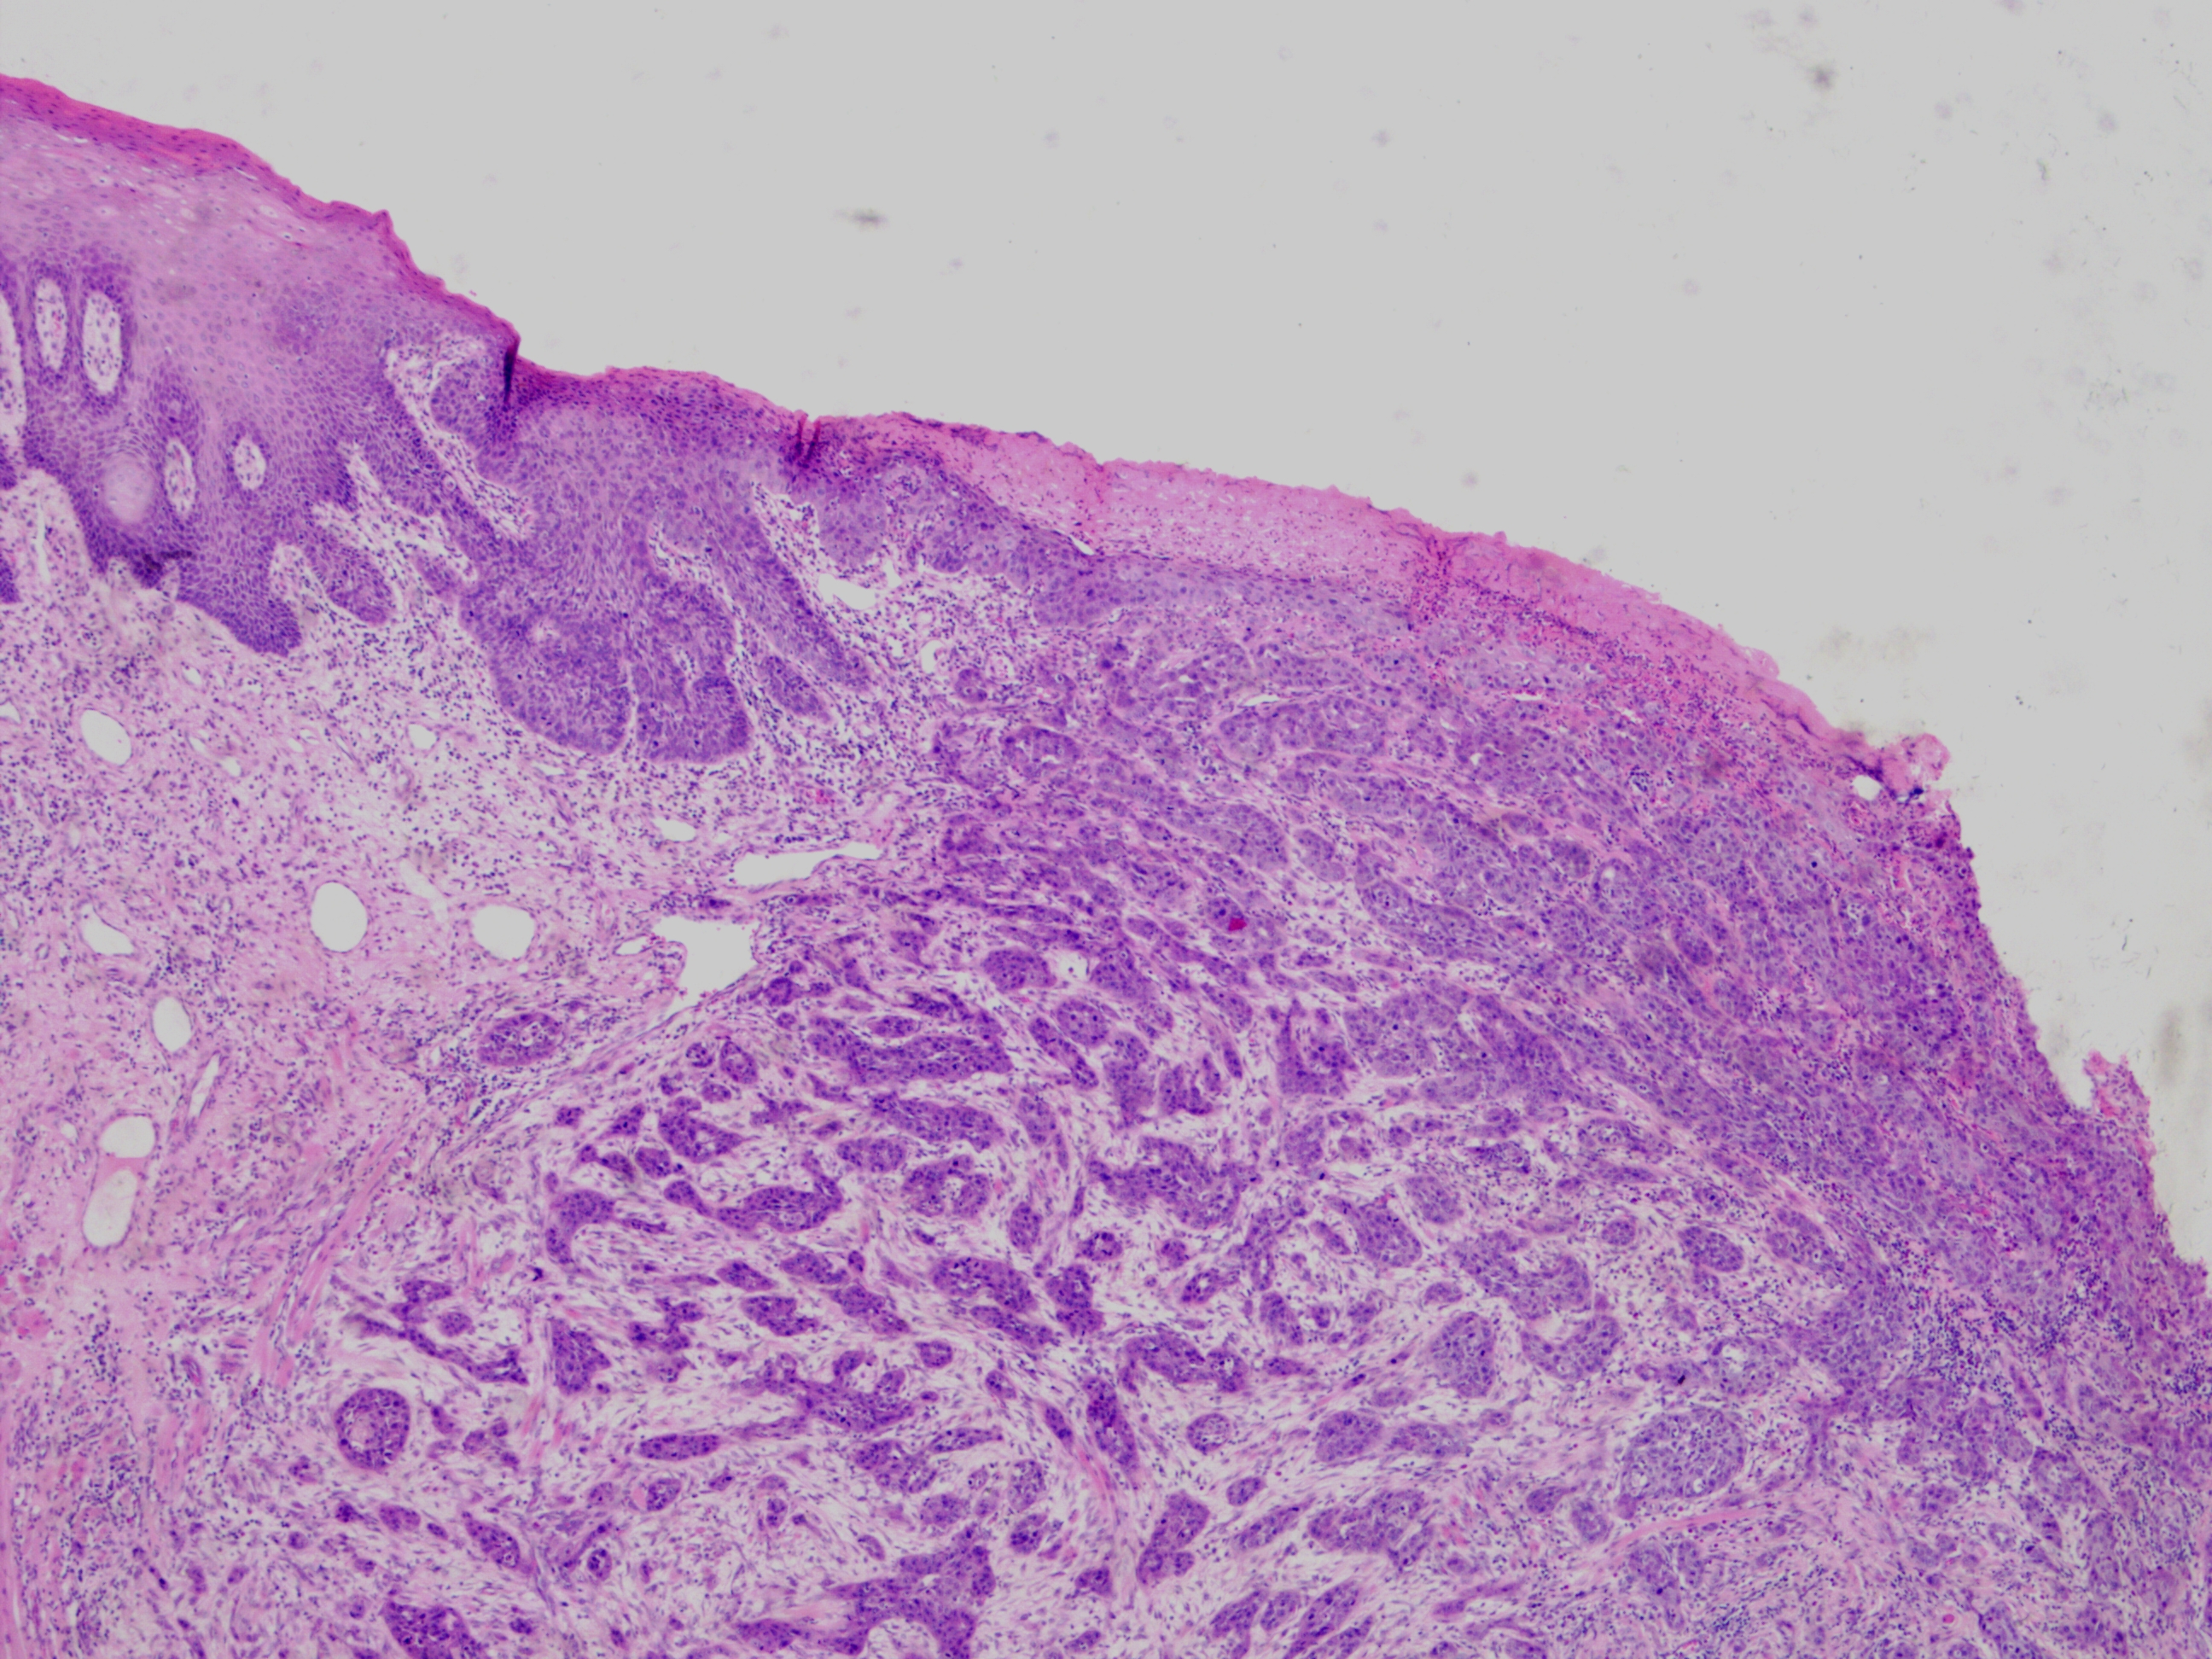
View 1: 4× objective.
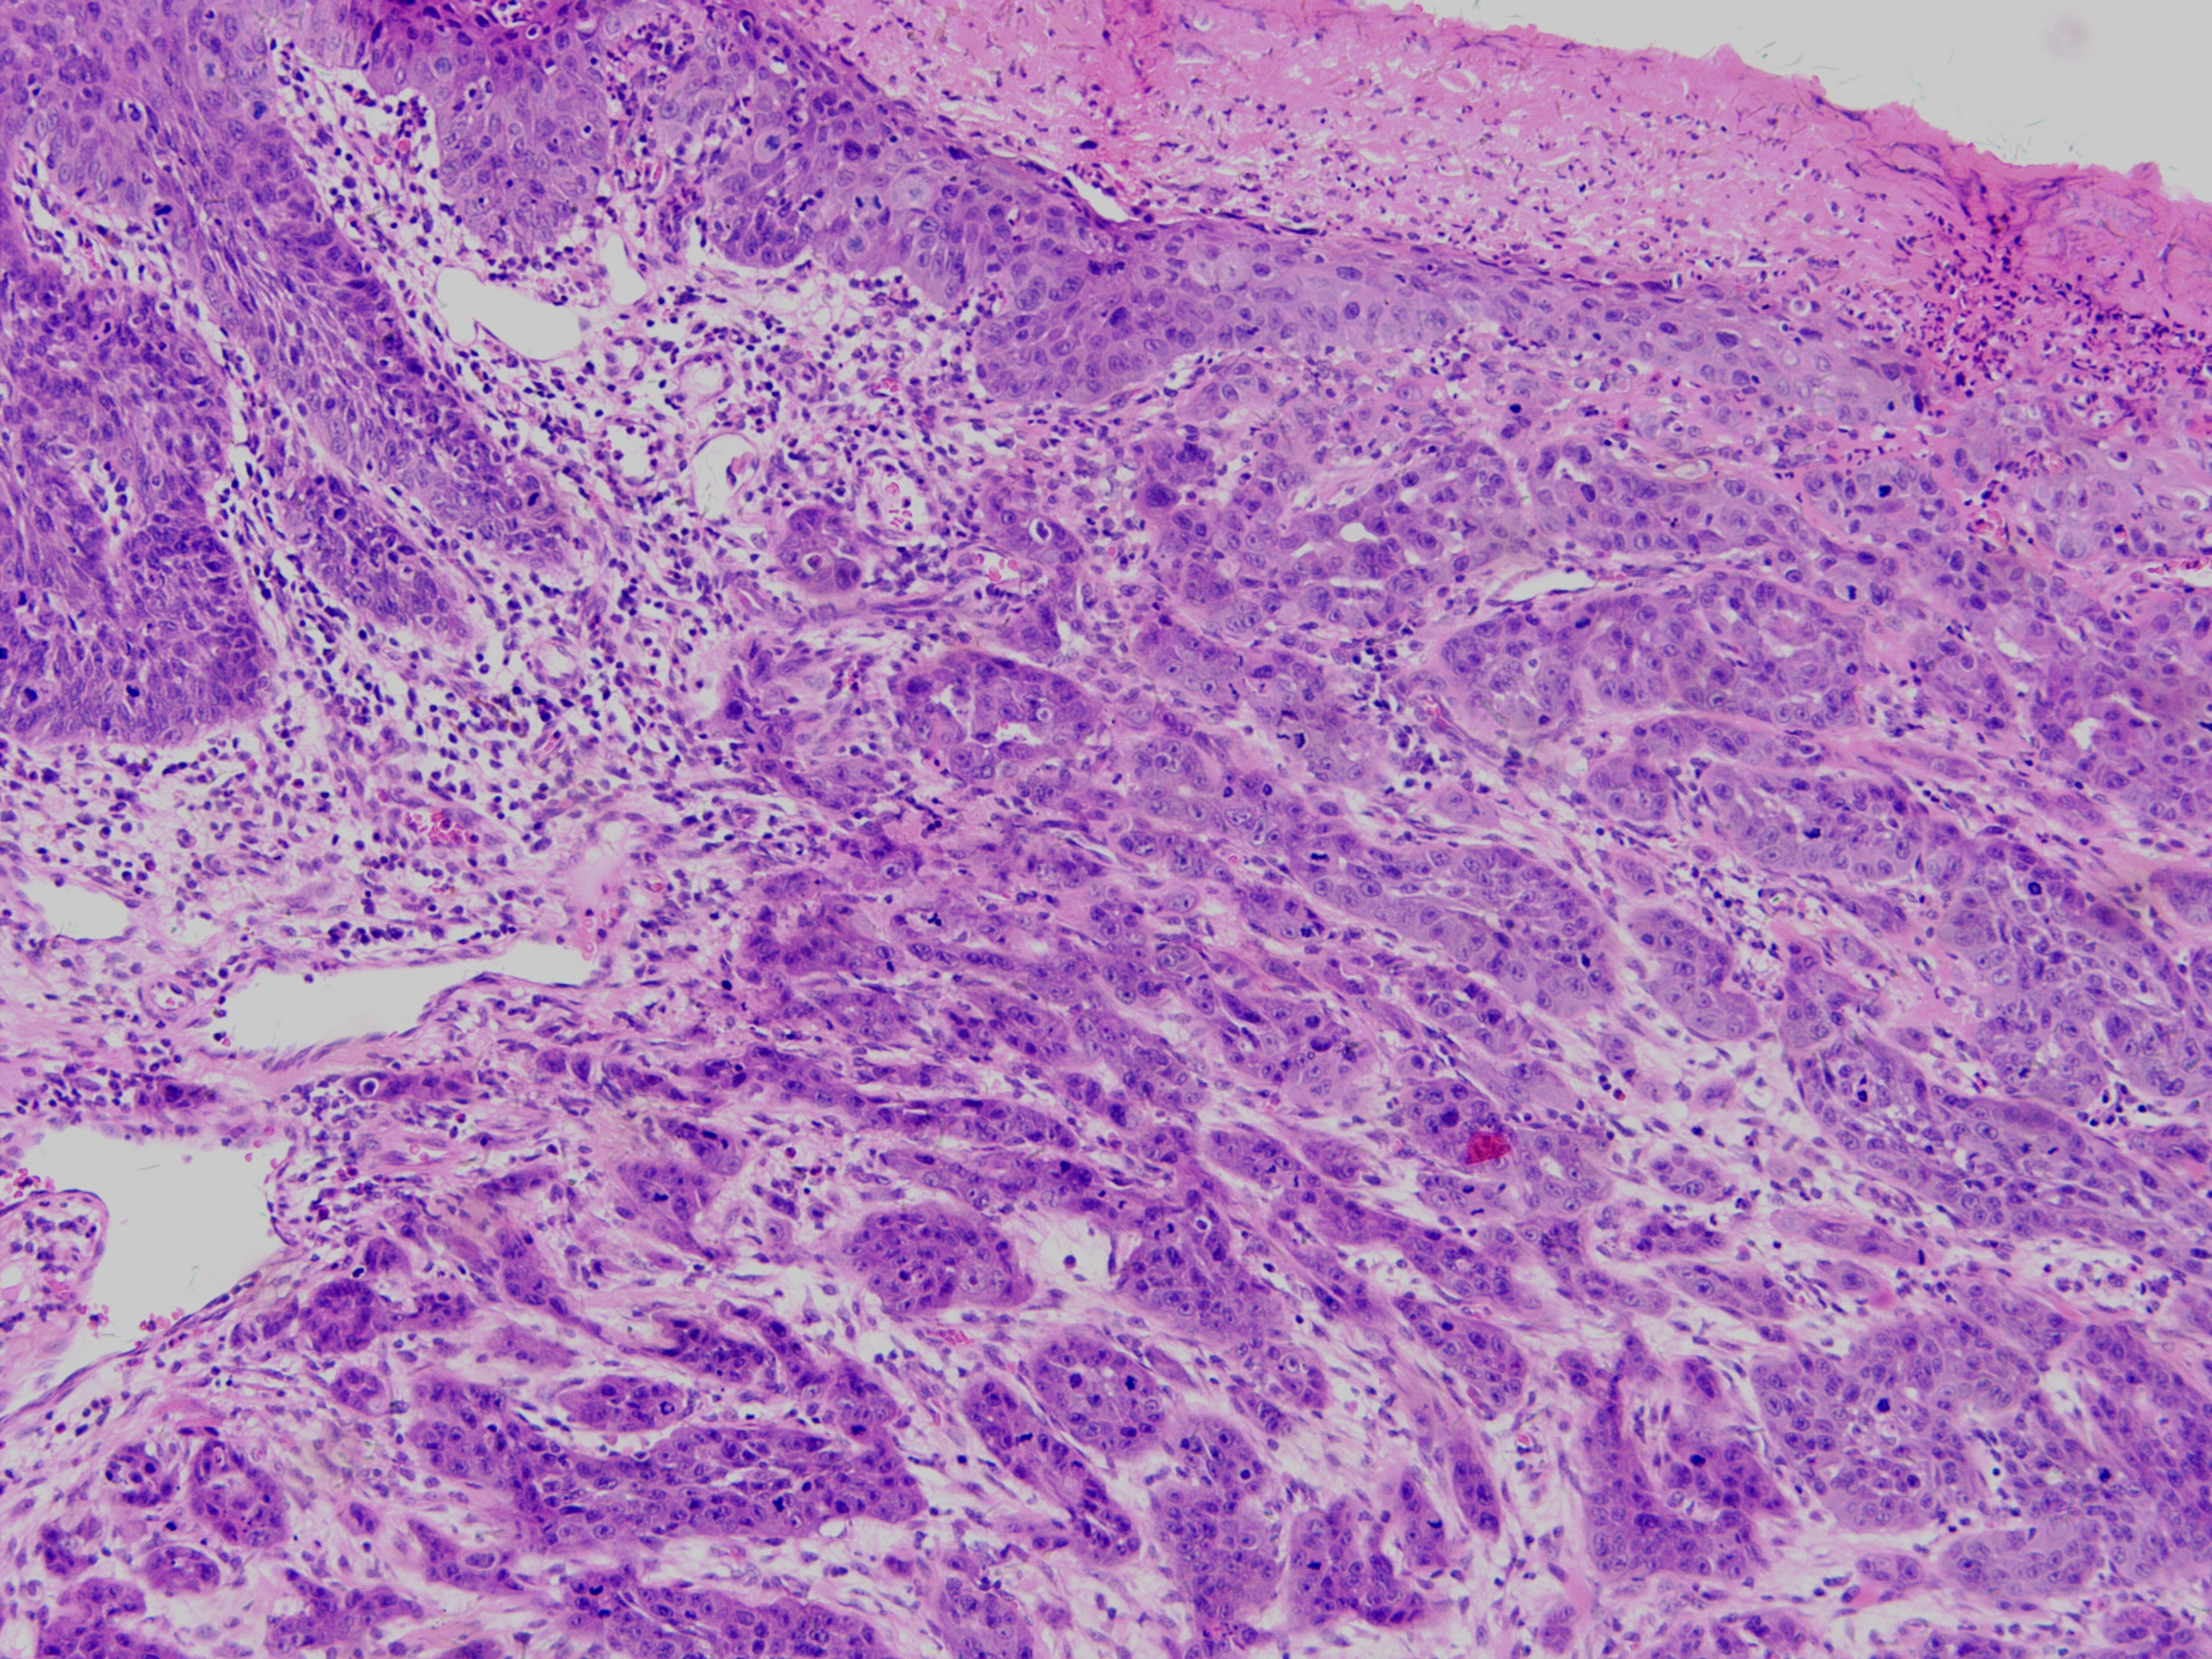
View 2: 10× objective.
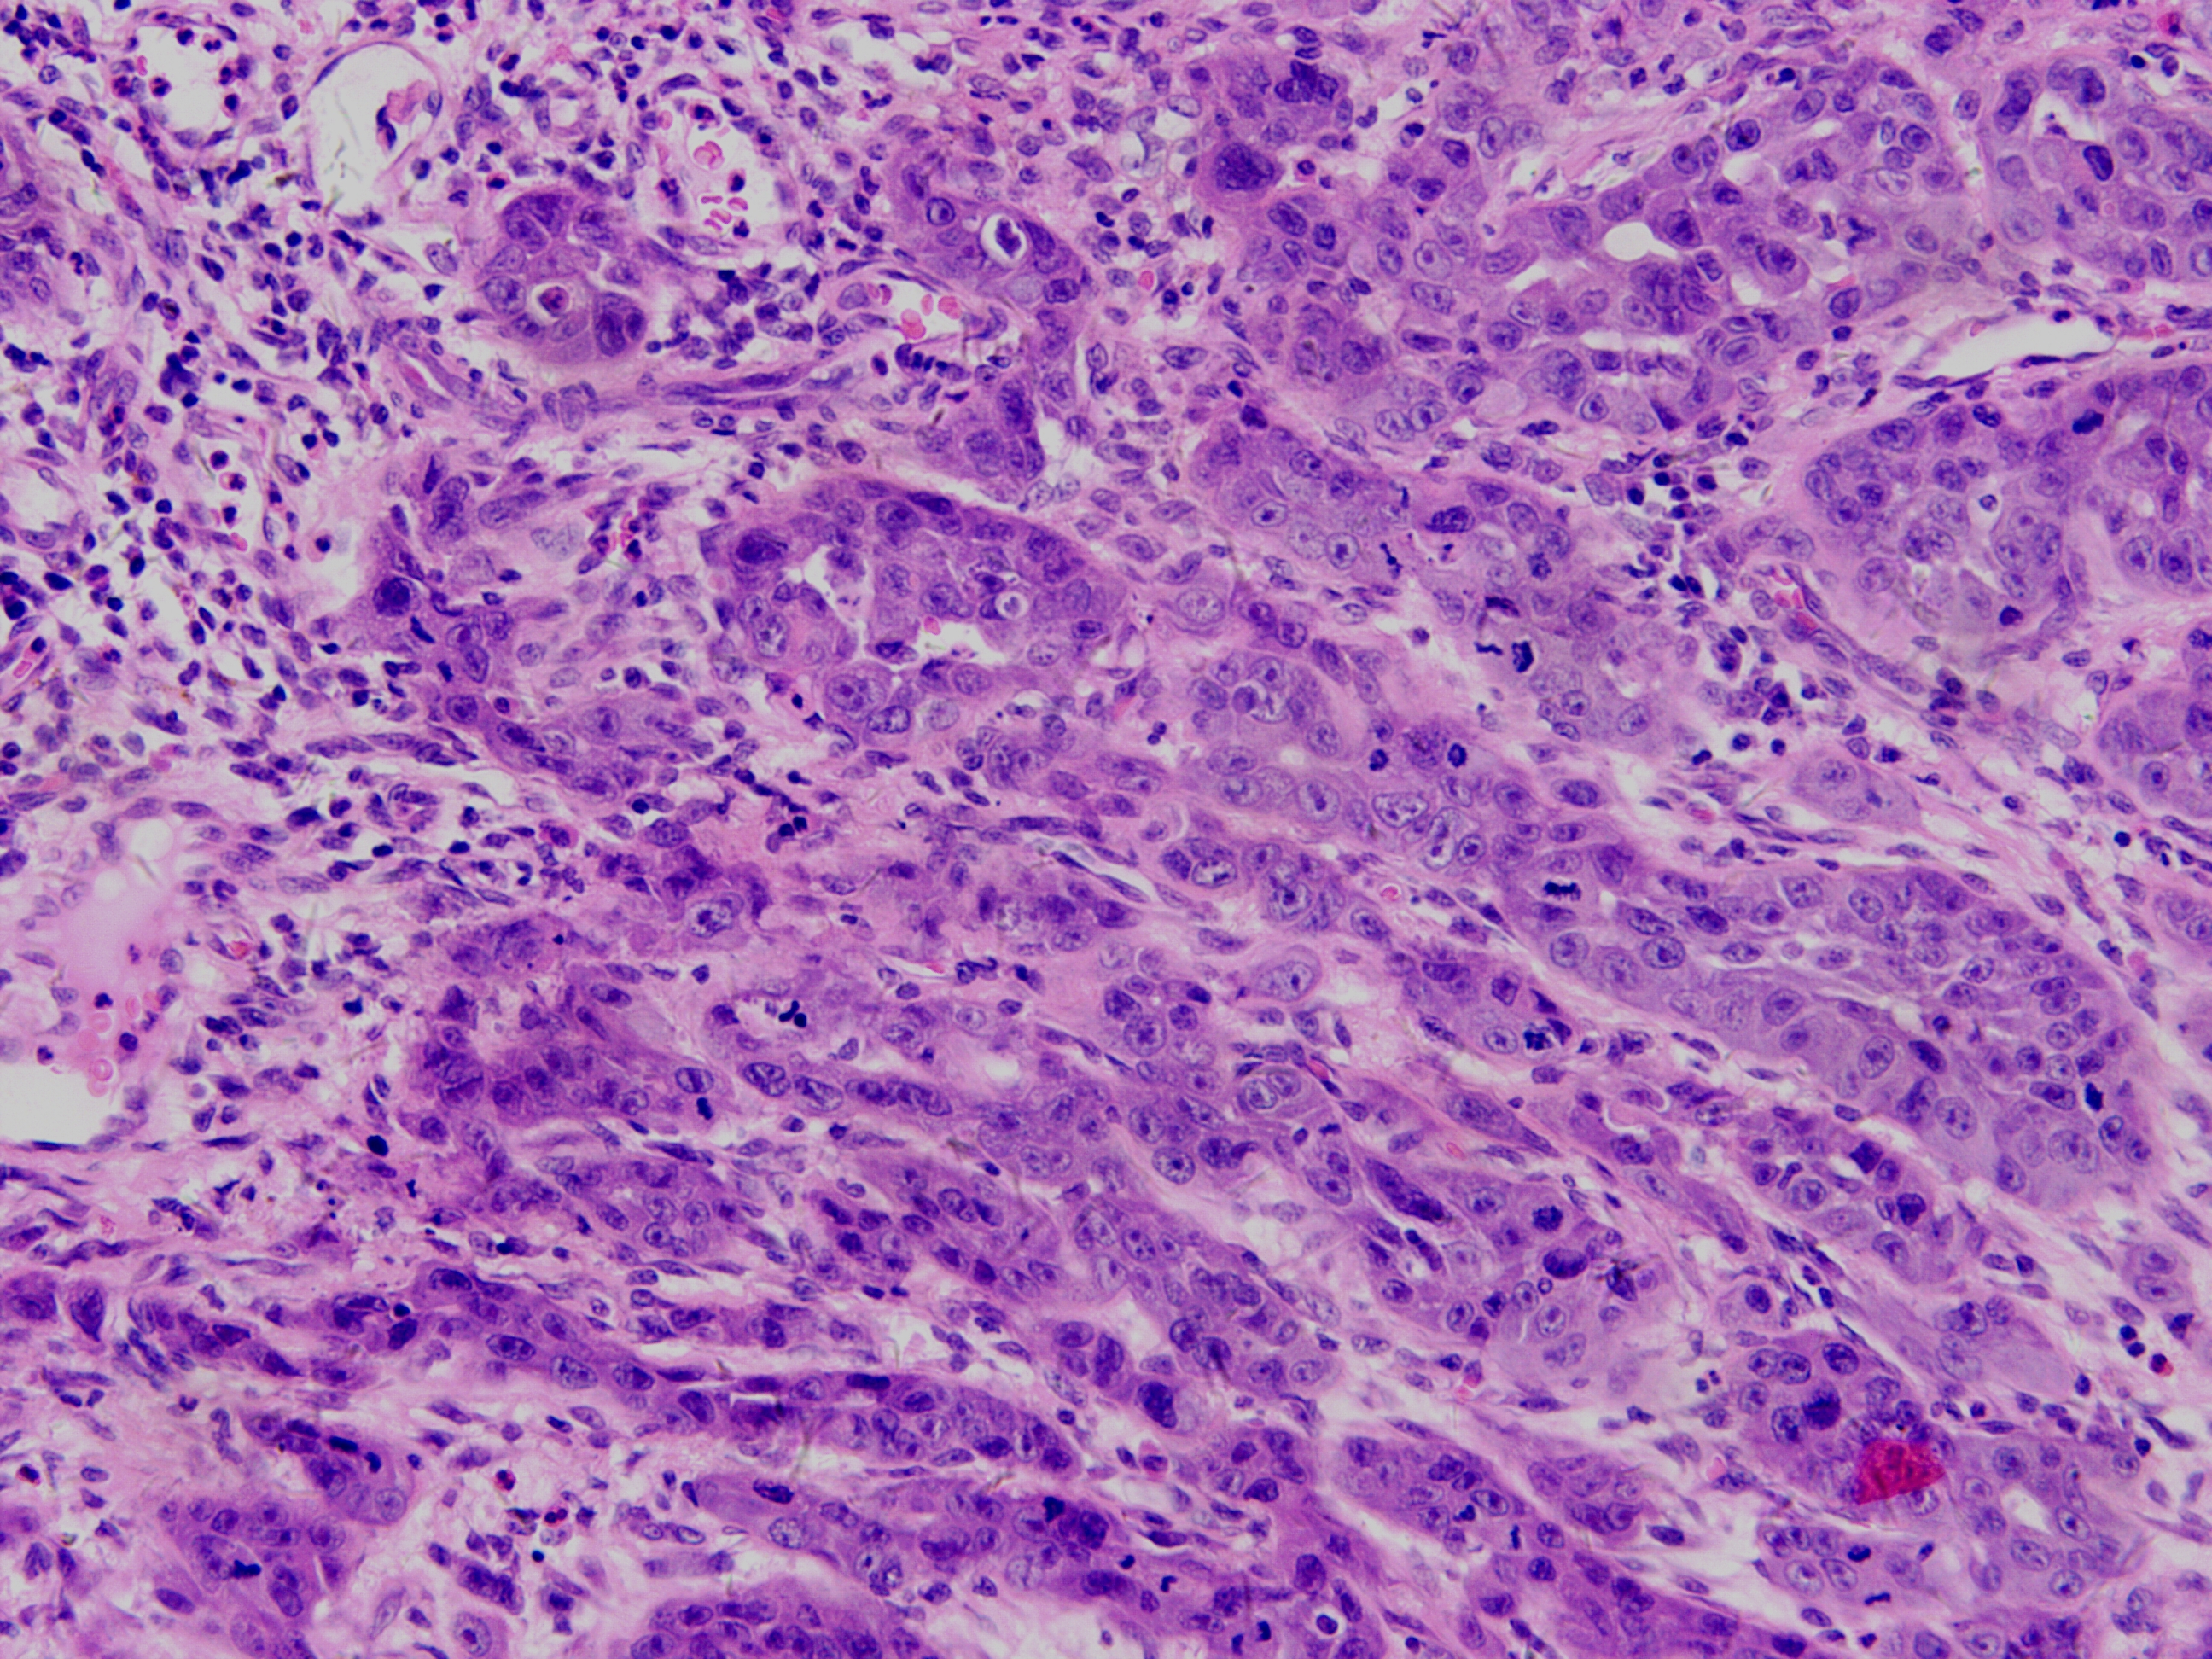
View 3: 20× objective.
Formalin-fixed, paraffin-embedded tissue from the mouth or throat, stained with H&E; three views of one area from the lesion.
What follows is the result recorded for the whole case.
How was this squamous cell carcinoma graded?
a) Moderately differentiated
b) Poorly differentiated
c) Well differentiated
Poorly differentiated (option b).